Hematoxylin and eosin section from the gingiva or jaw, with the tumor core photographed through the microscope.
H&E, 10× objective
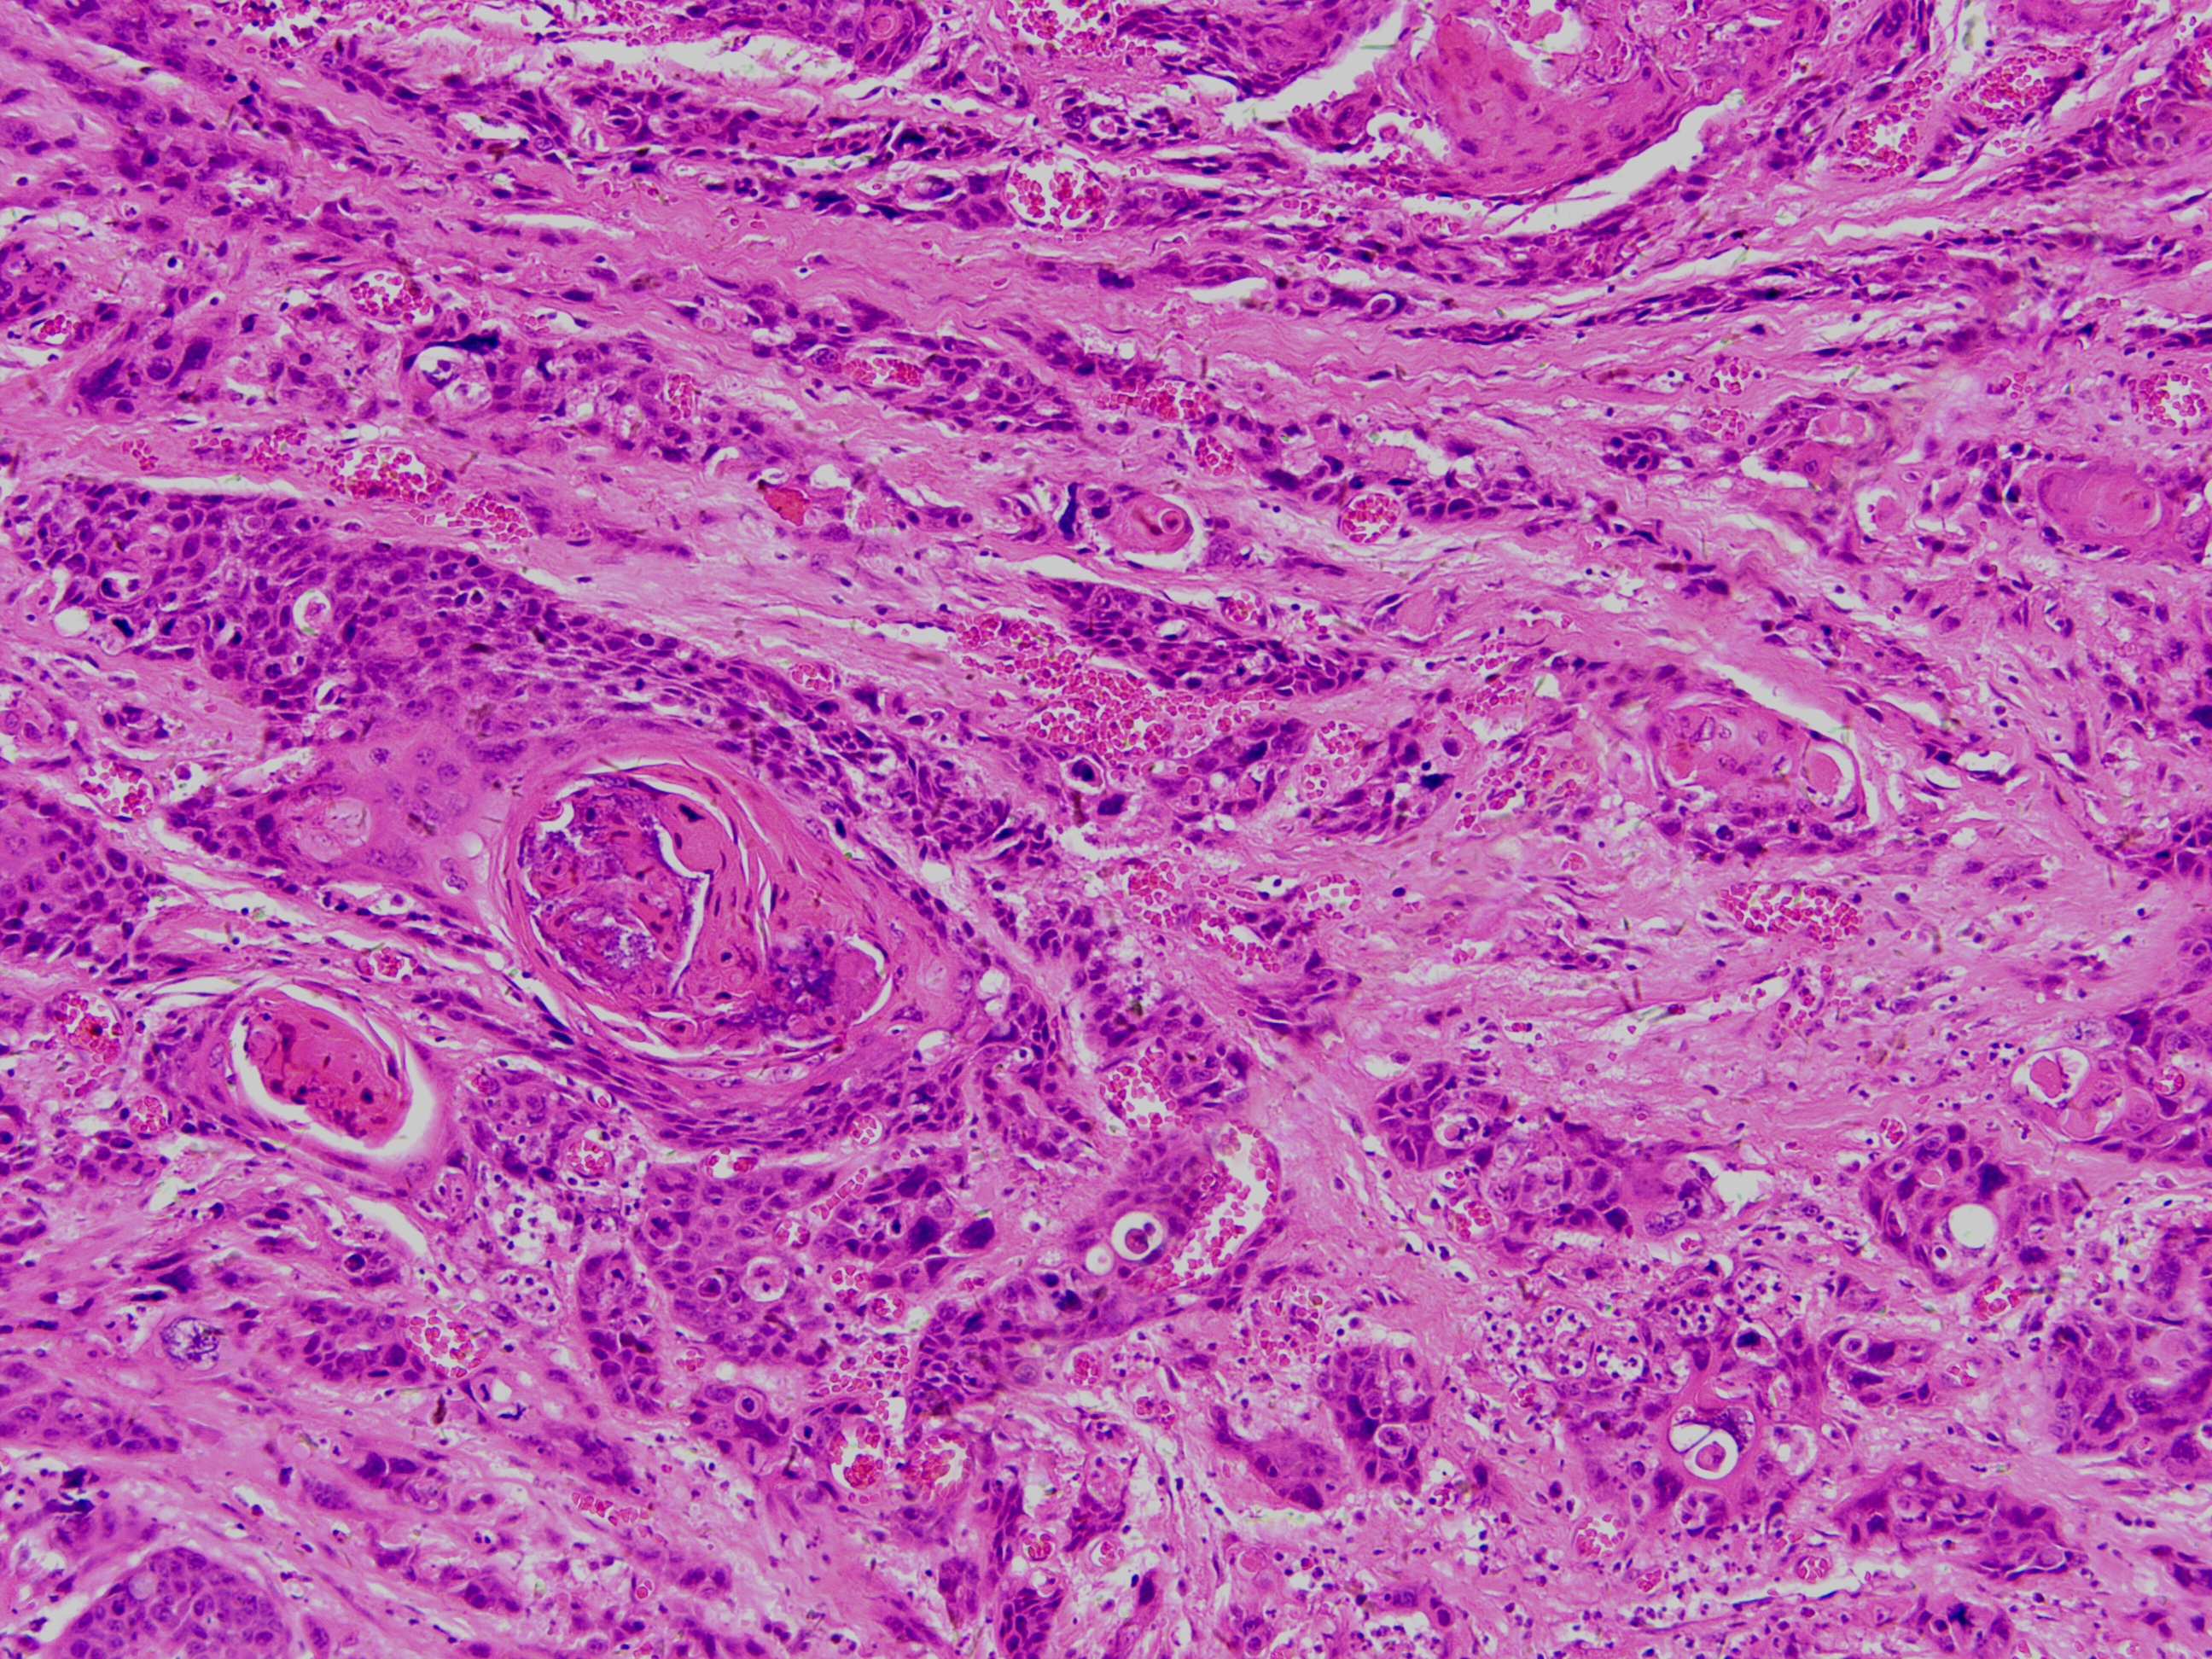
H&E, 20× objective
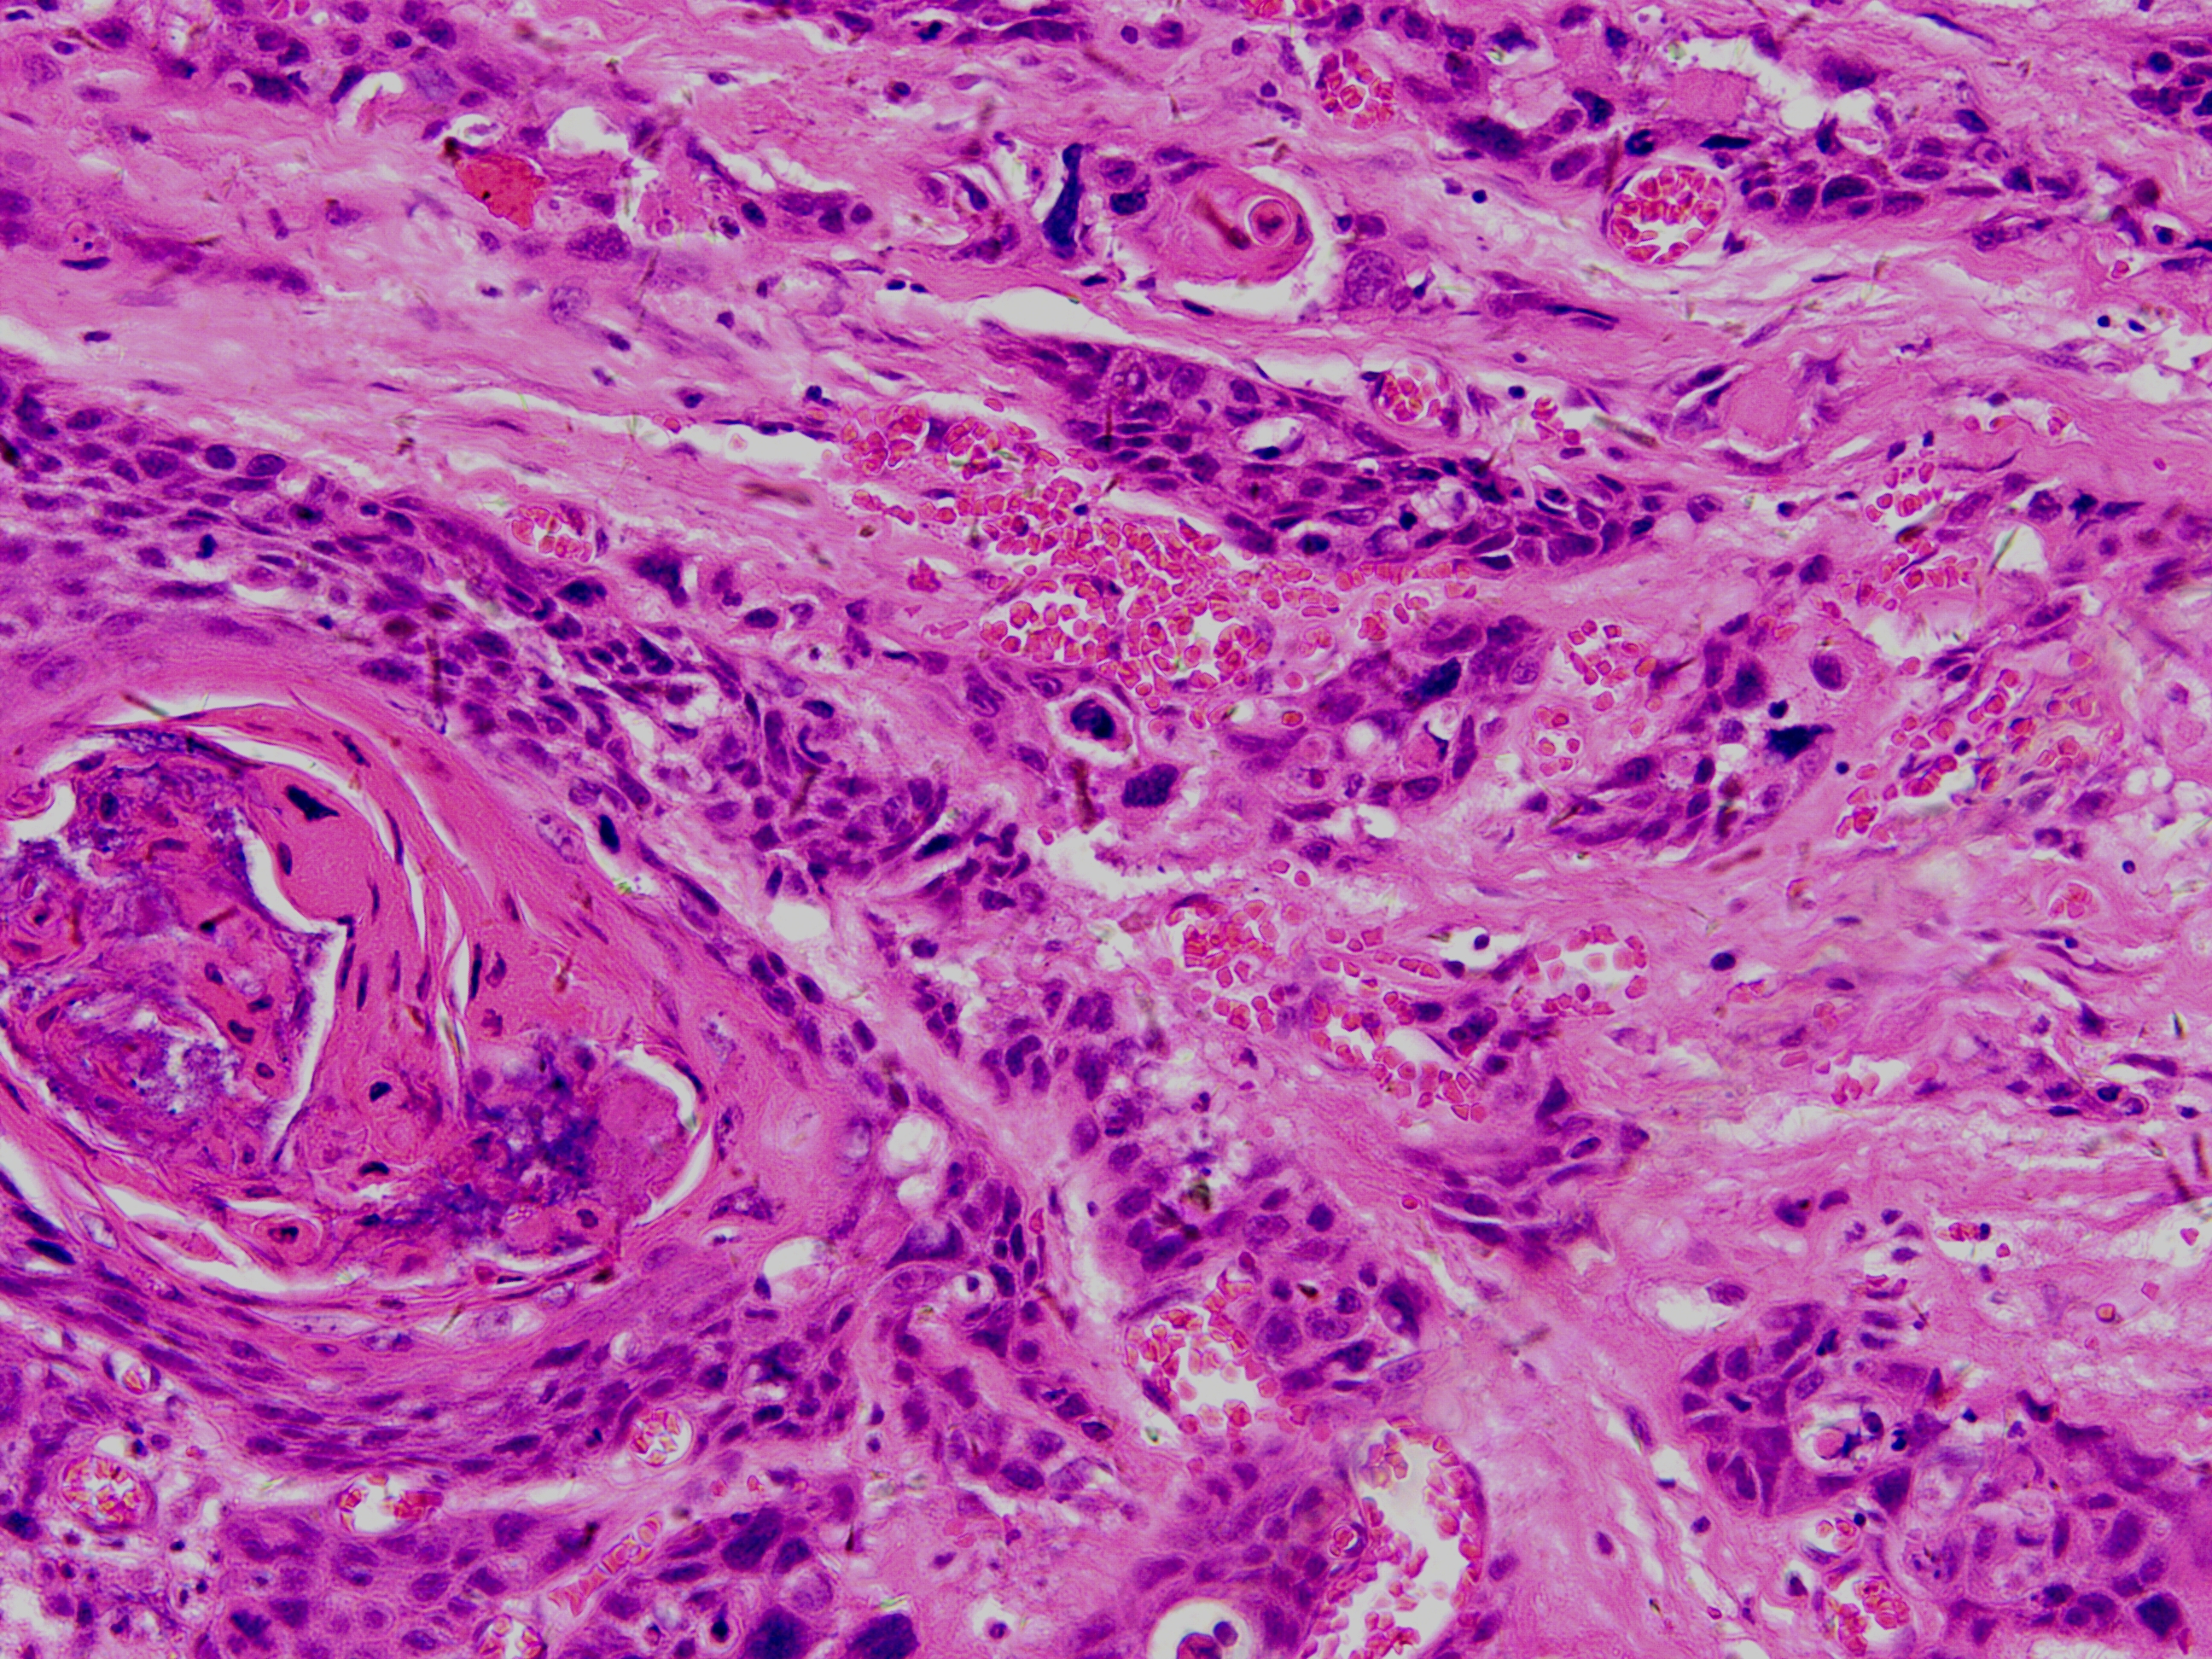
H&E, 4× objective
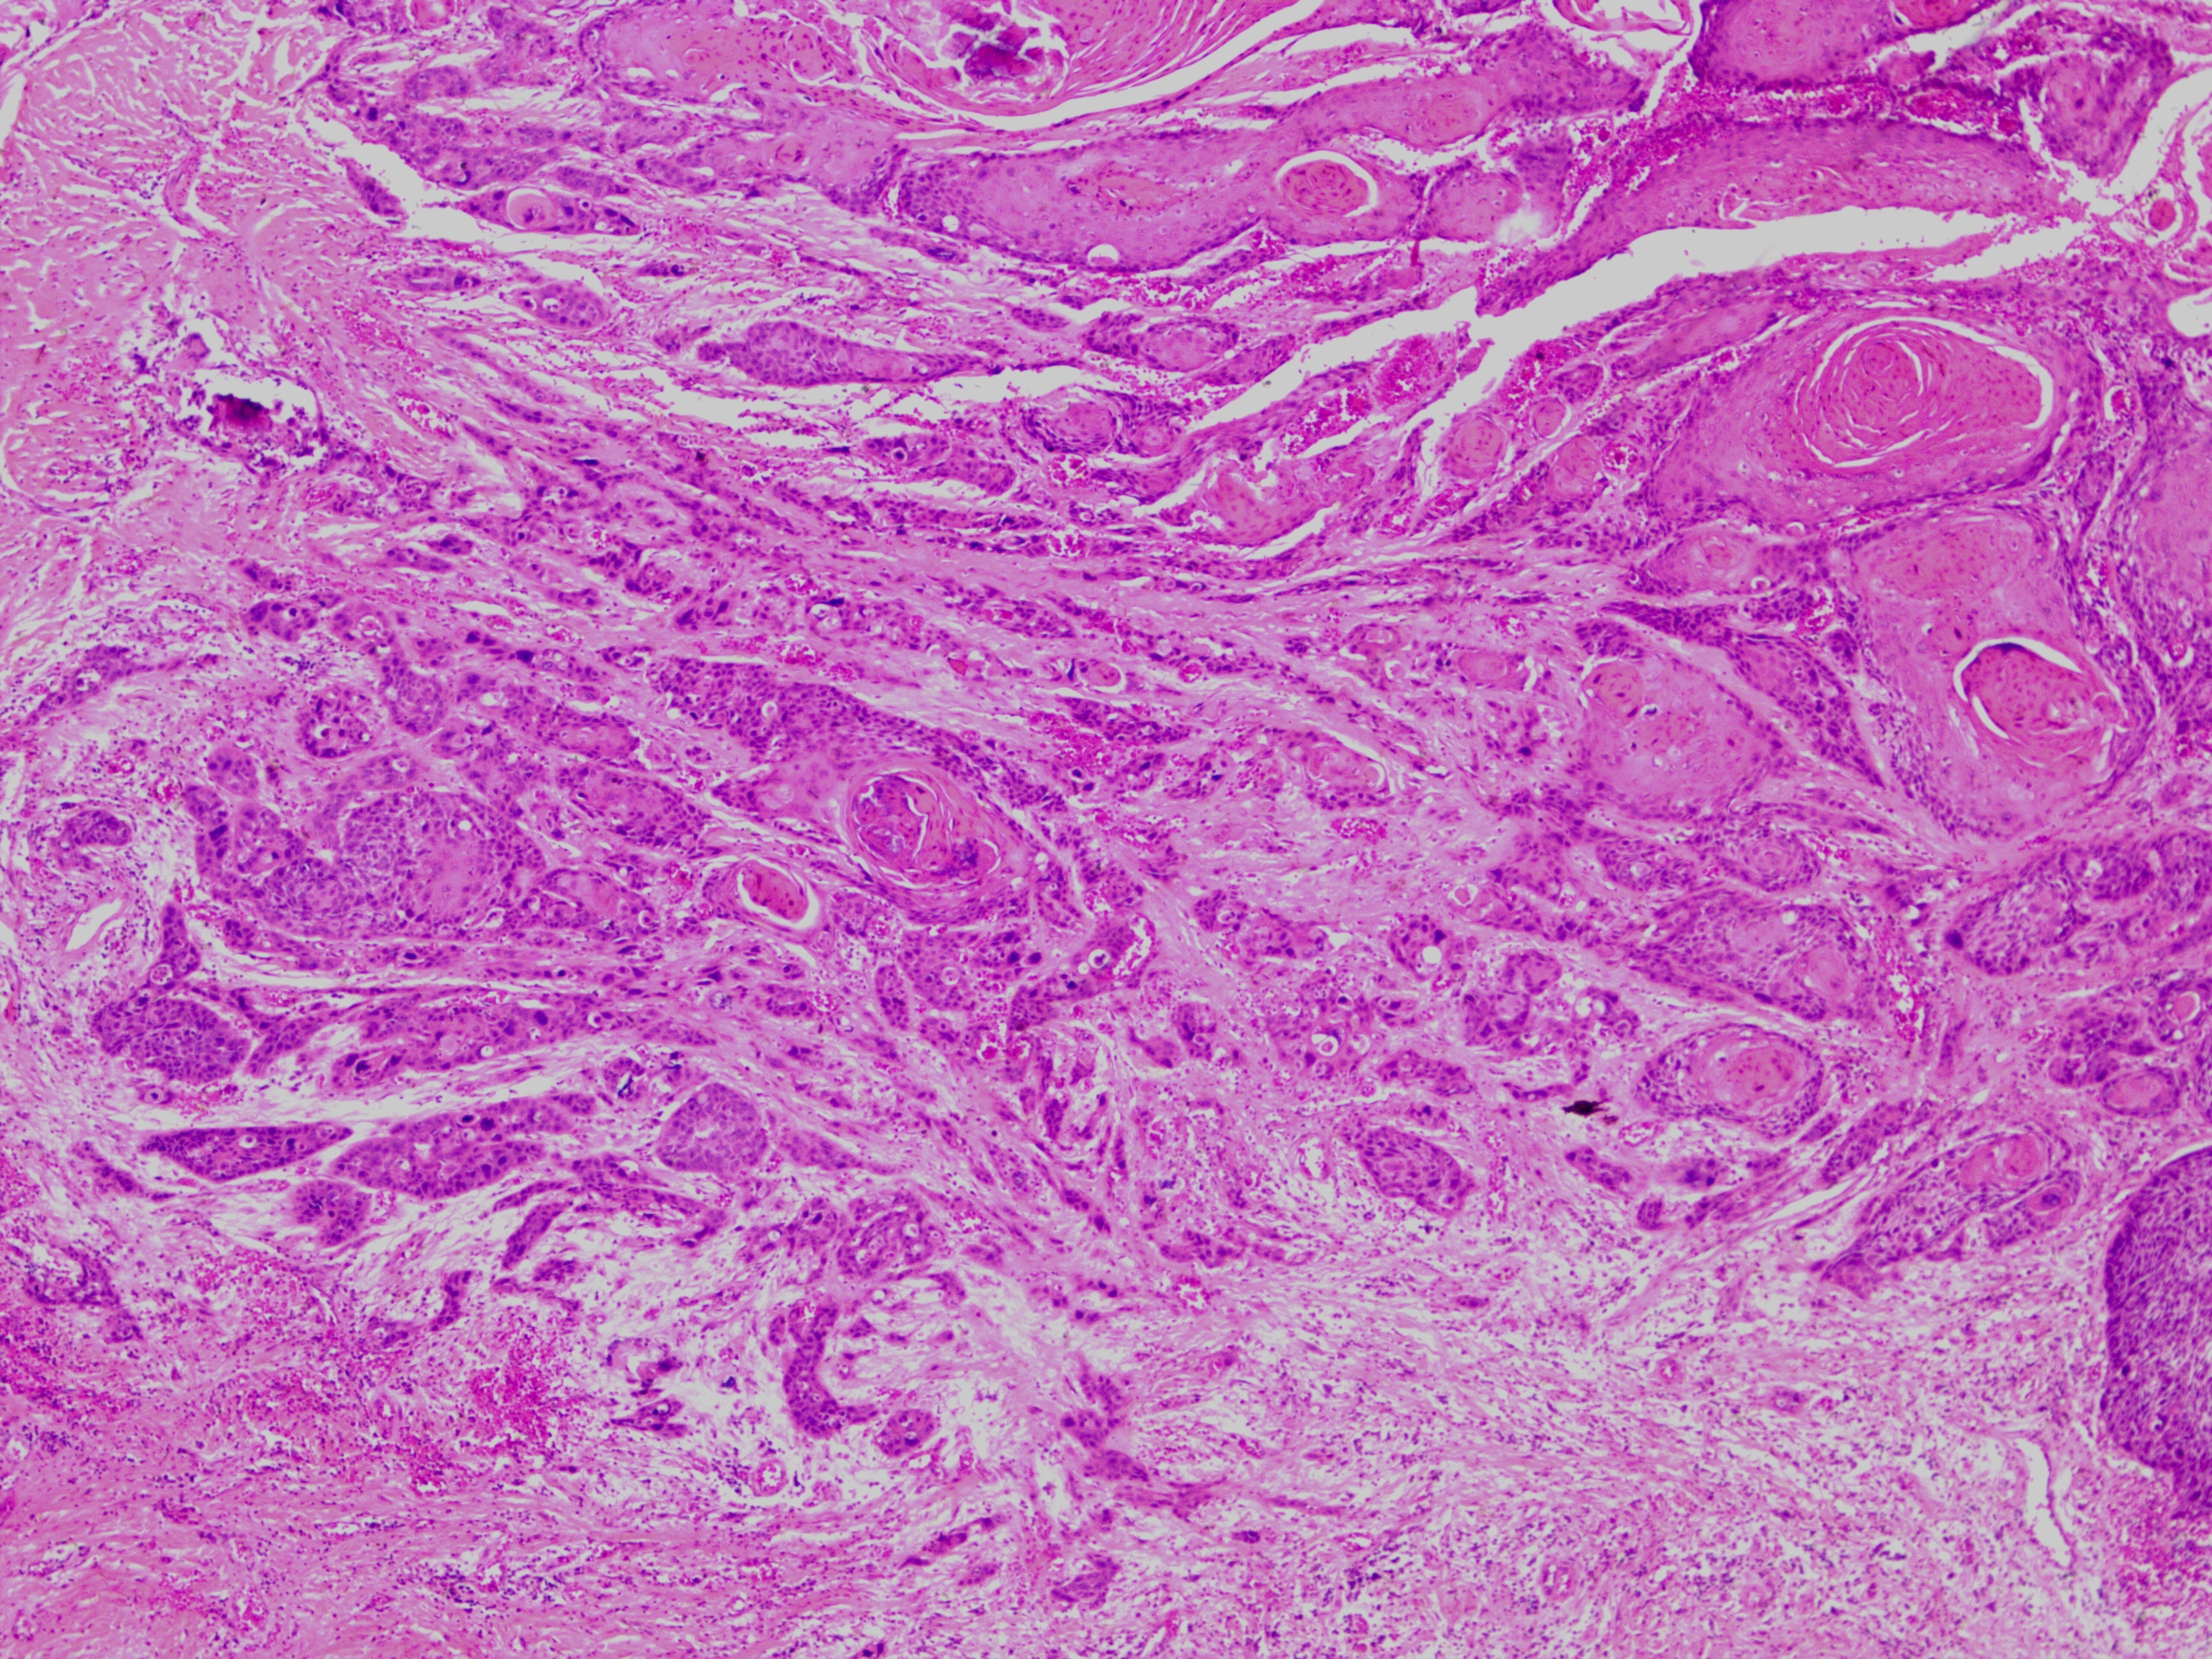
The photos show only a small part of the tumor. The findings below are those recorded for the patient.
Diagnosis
Squamous cell carcinoma, moderately differentiated.
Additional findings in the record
The record does not list perineural invasion, intravascular tumor emboli or lymph node metastasis. The record gives the resection margin as negative.